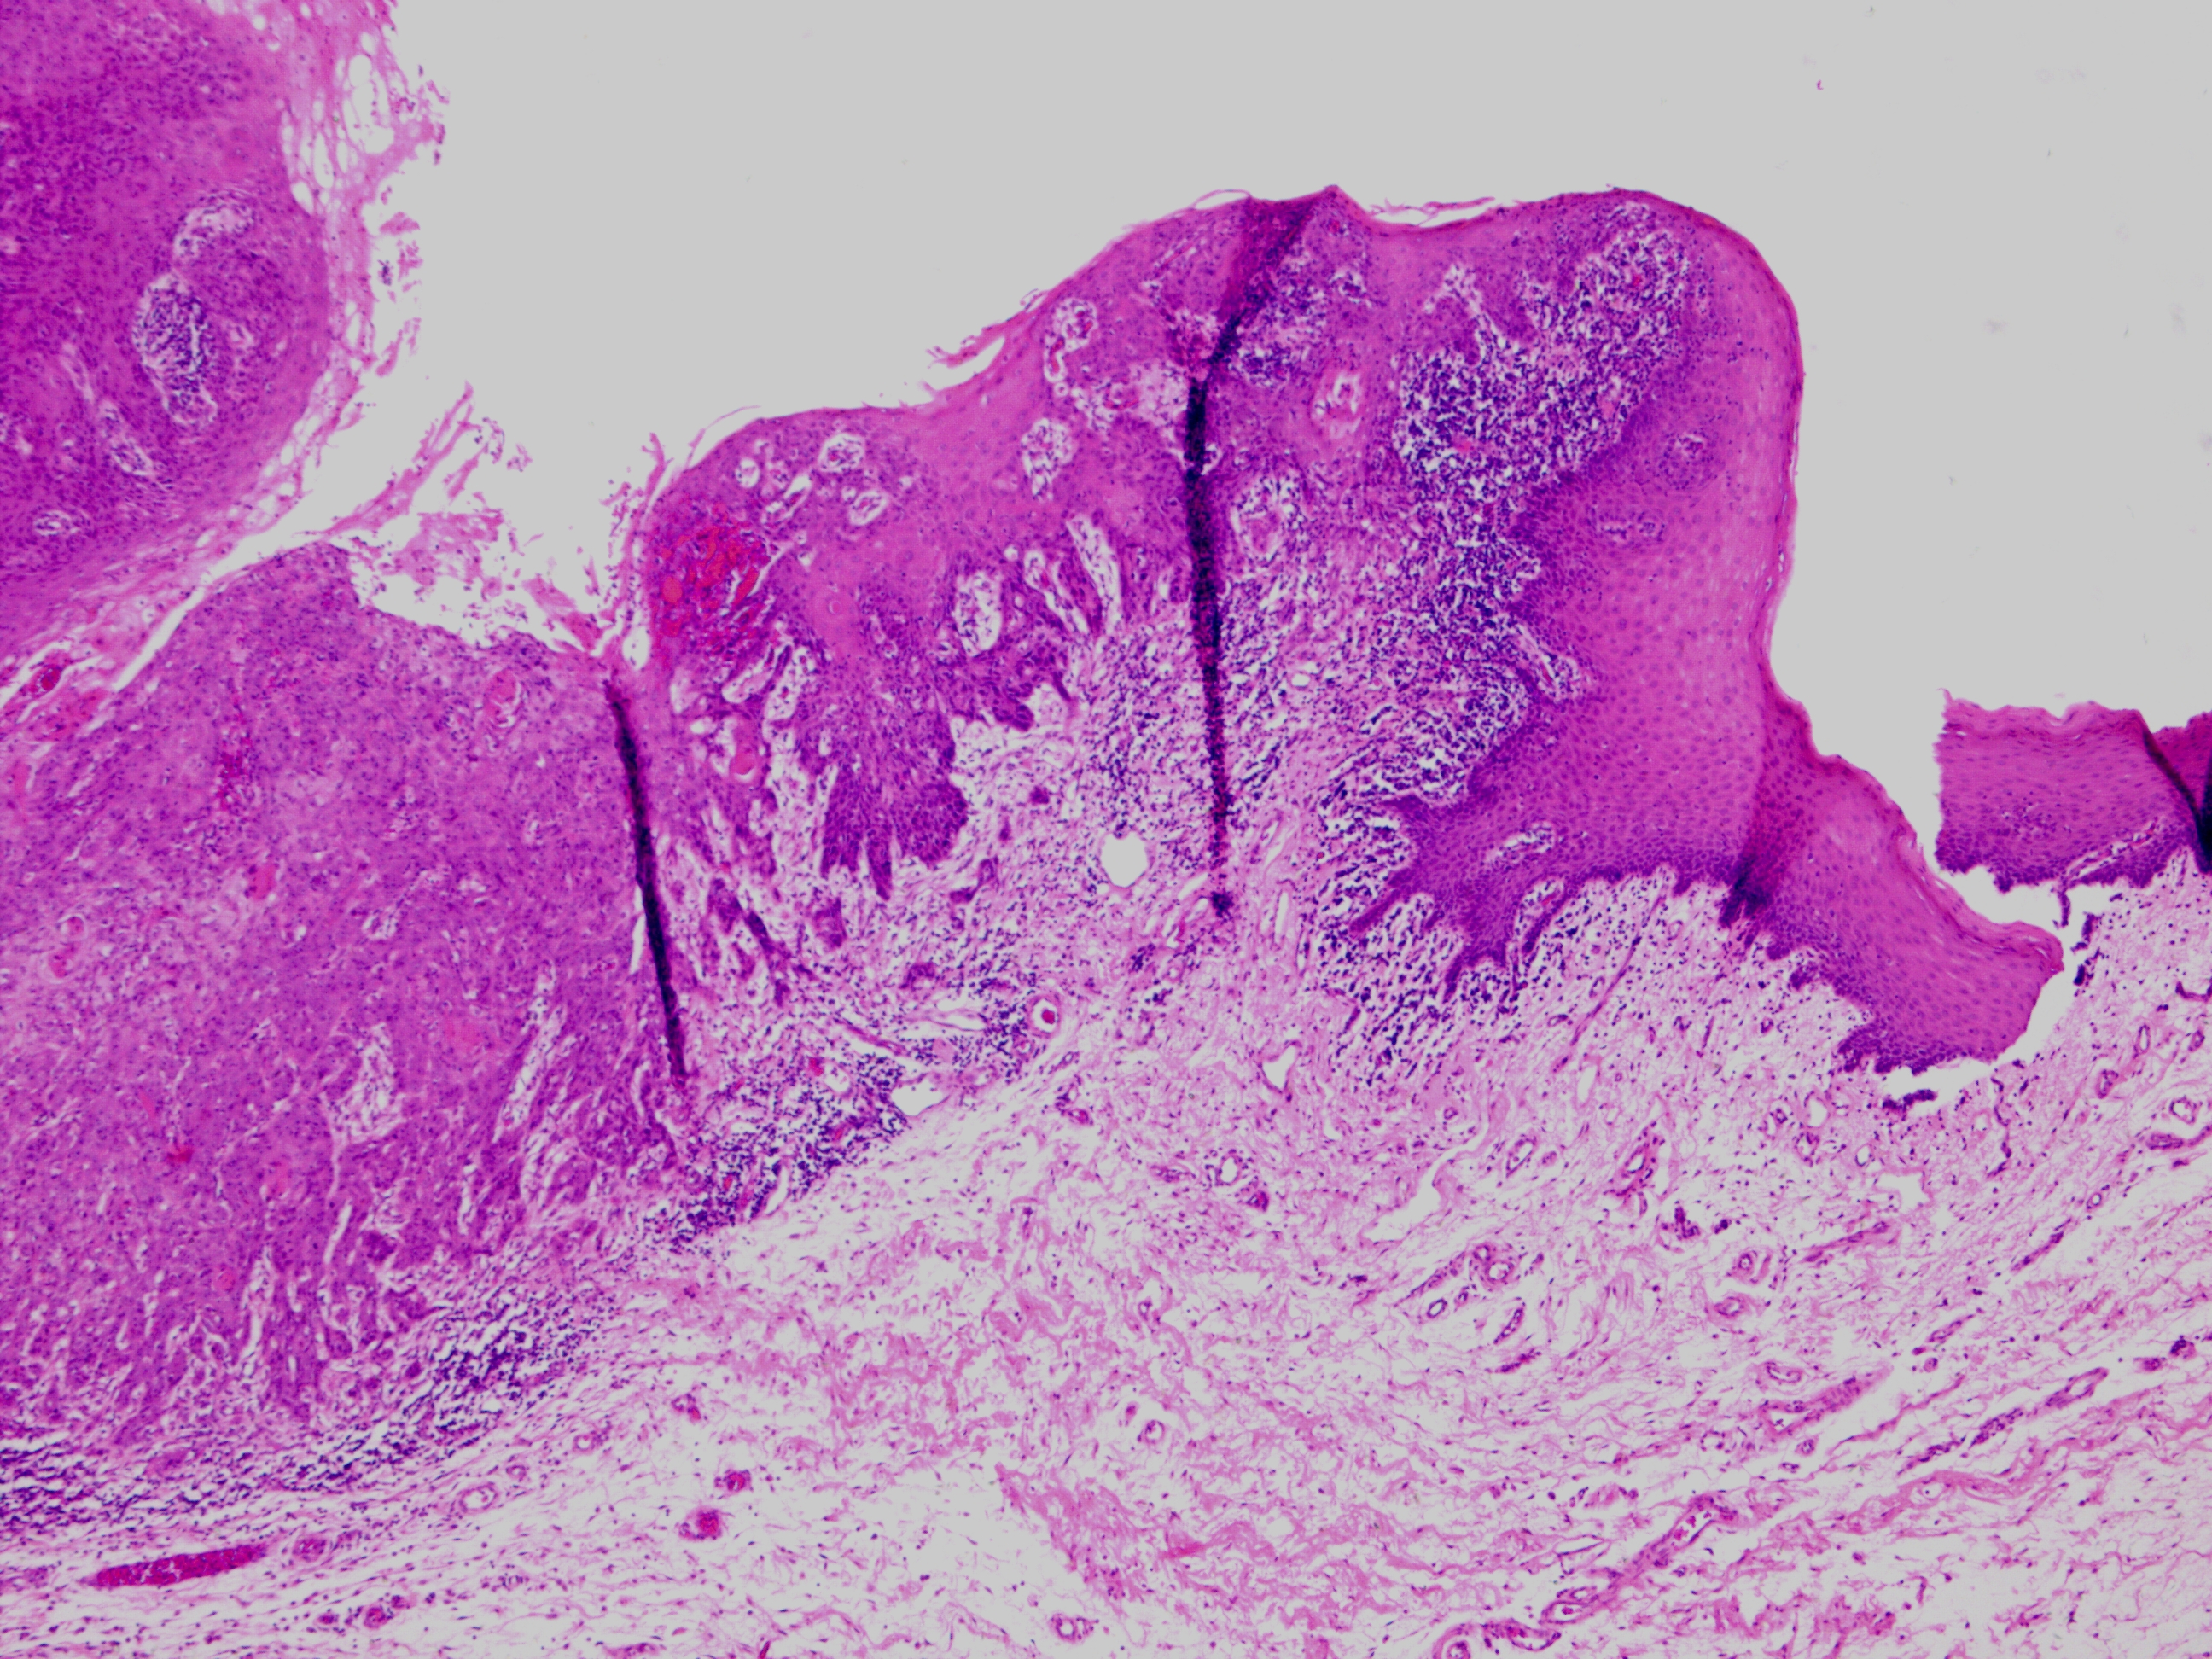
View 1: original magnification ×40.
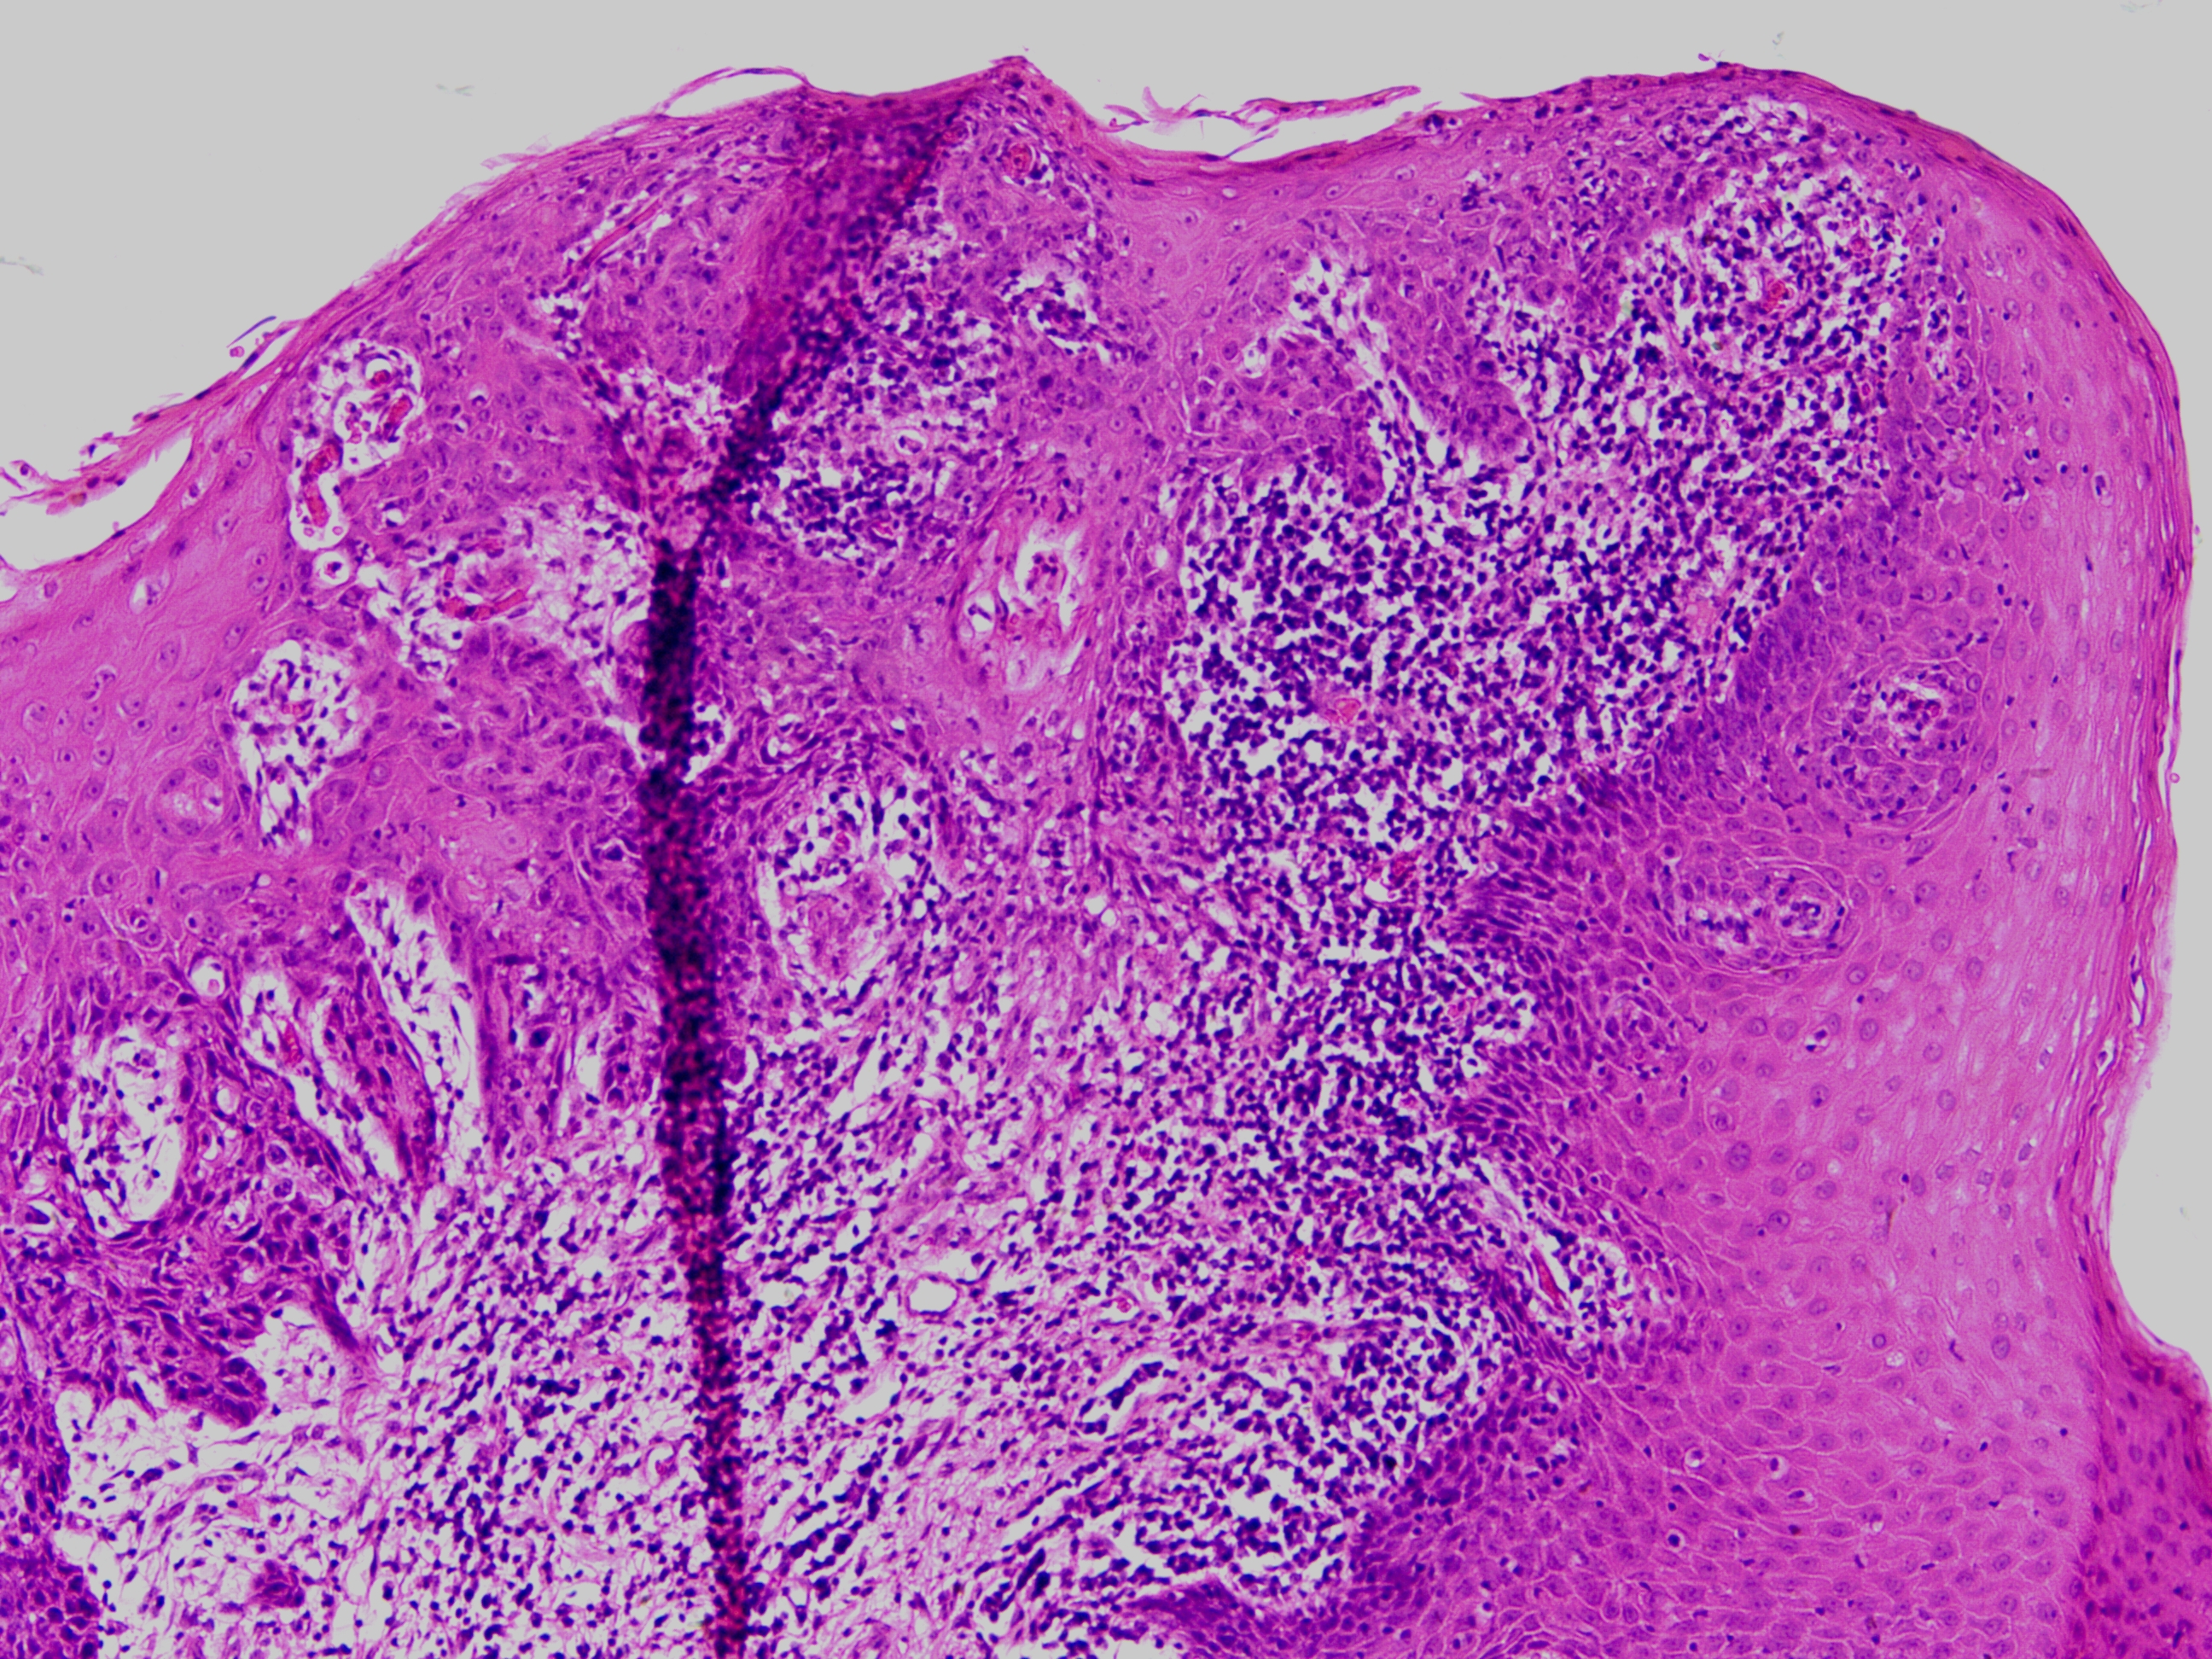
View 2: original magnification ×100.
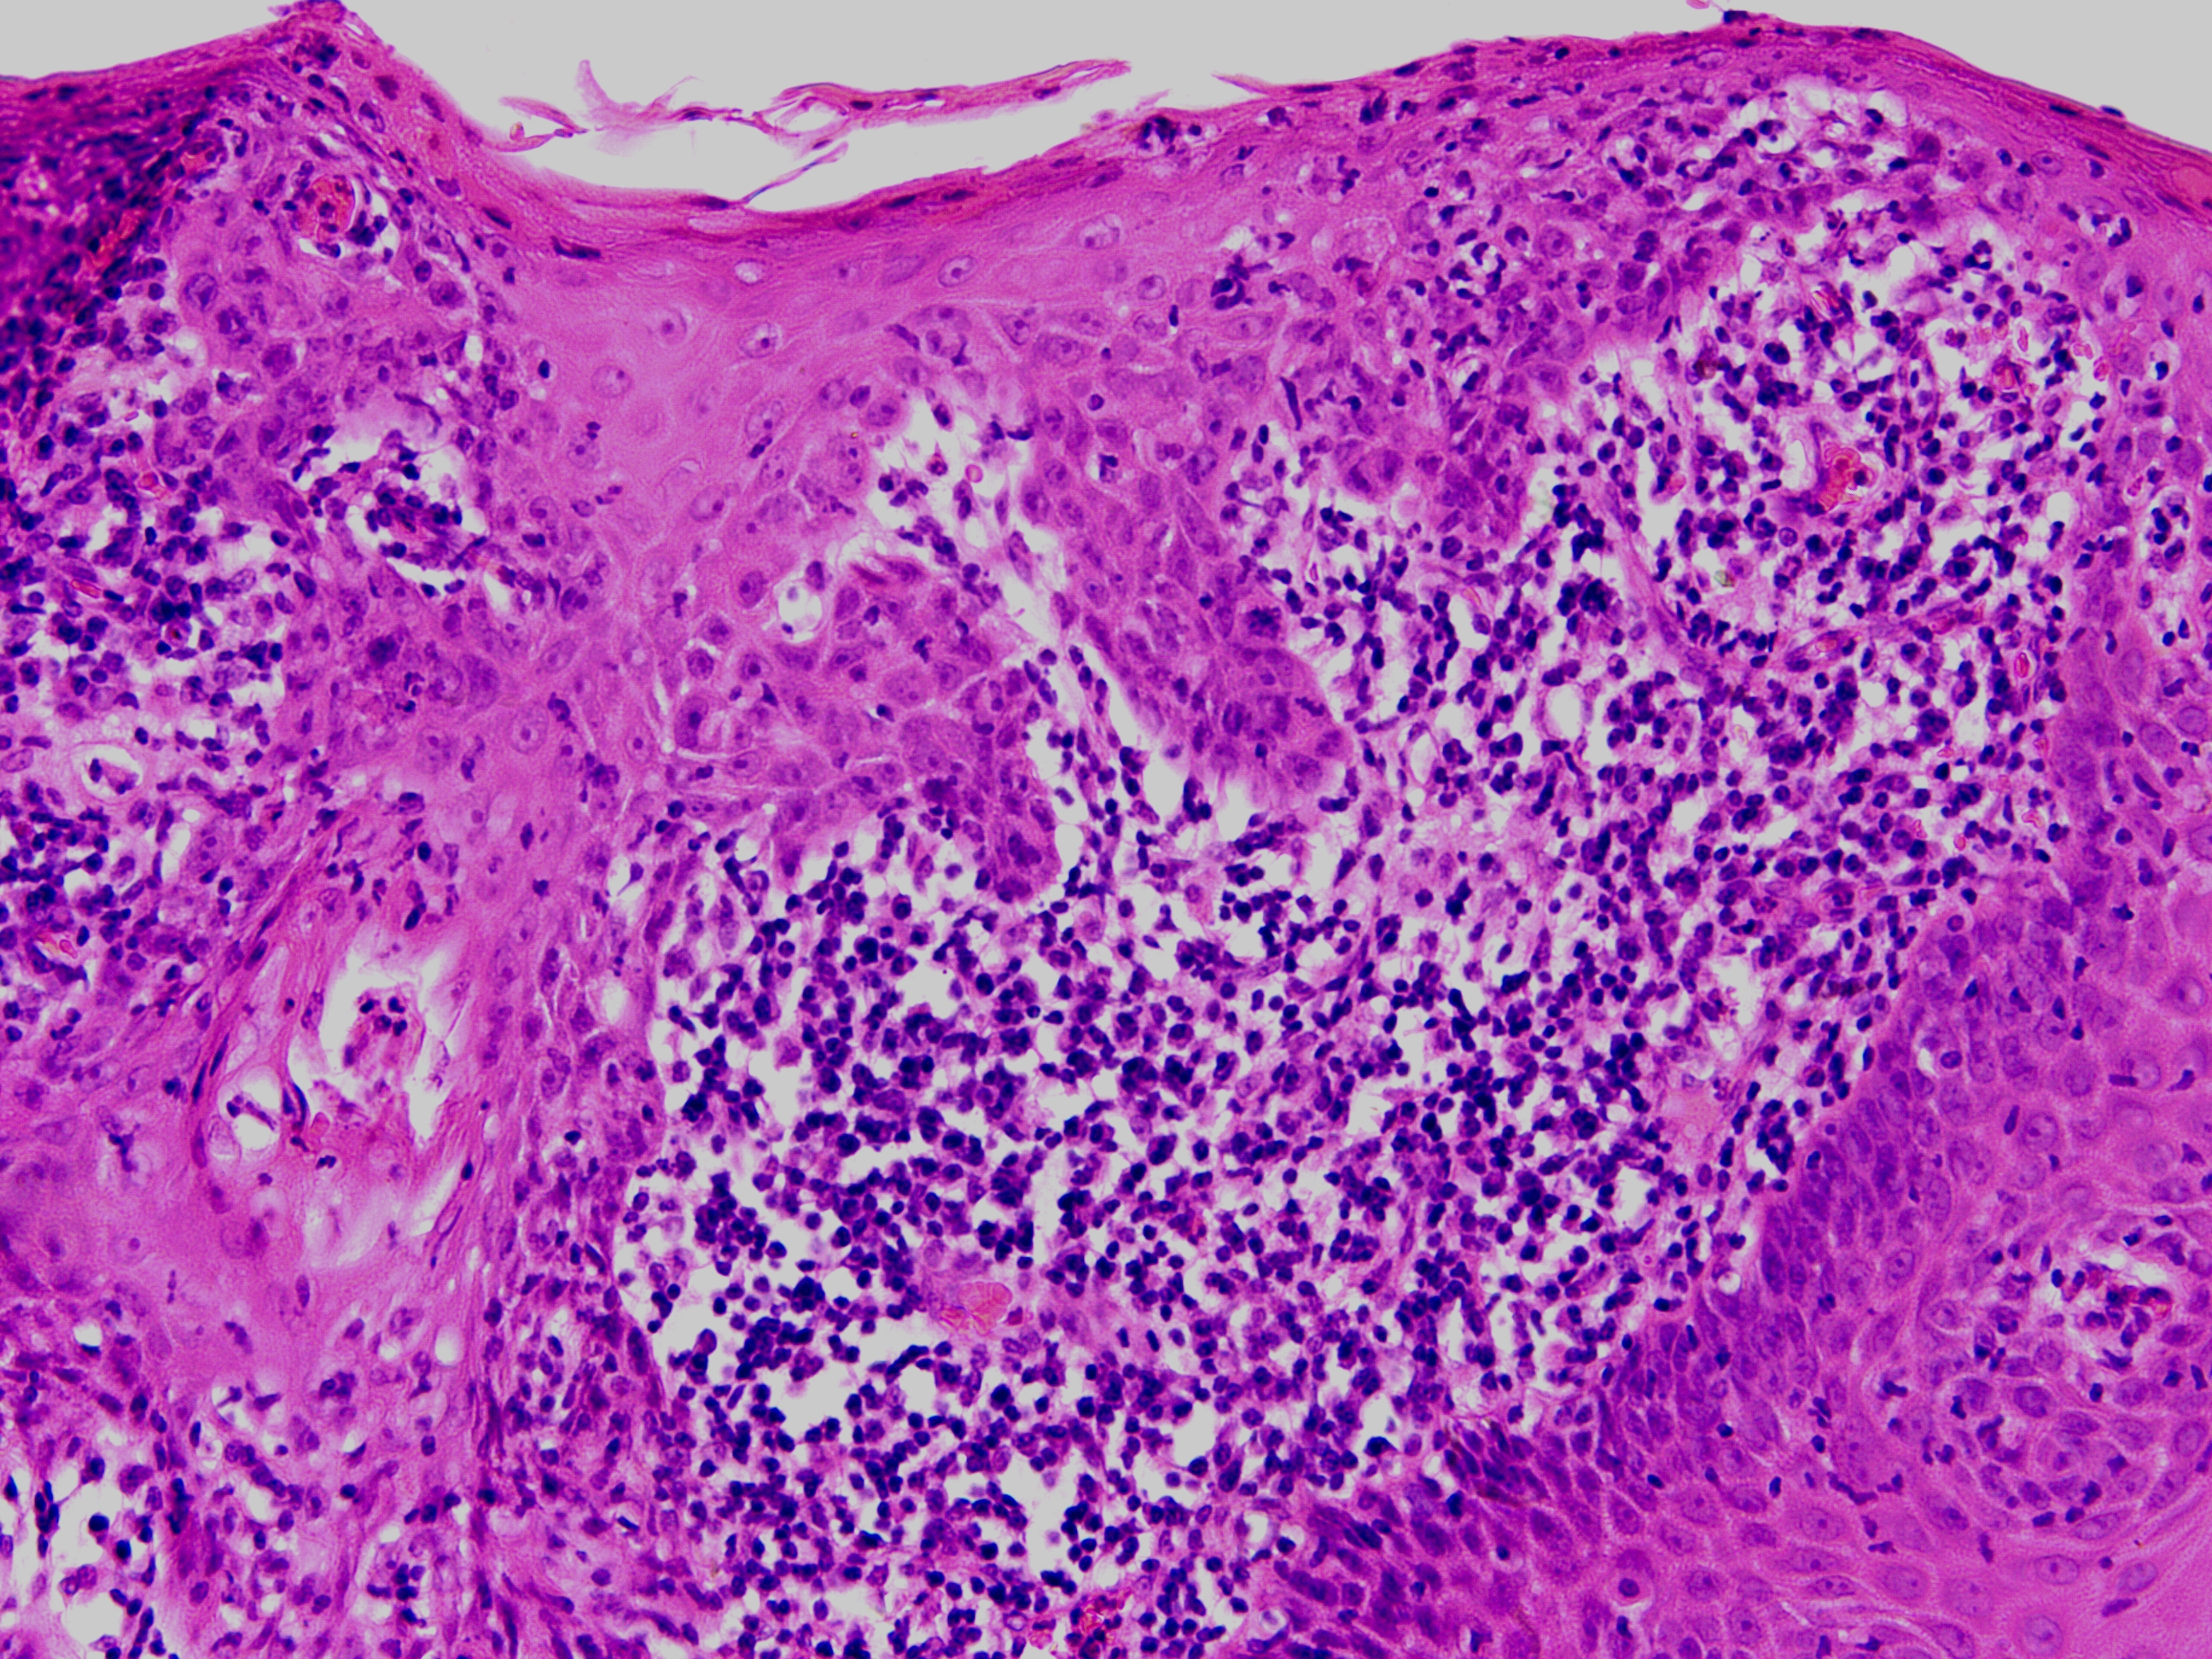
View 3: original magnification ×200.
Hematoxylin and eosin section from the gingiva or jaw, with the tumor photographed through the microscope.
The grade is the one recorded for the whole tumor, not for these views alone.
{
  "diagnosis": "oral squamous cell carcinoma",
  "differentiation": "well differentiated"
}